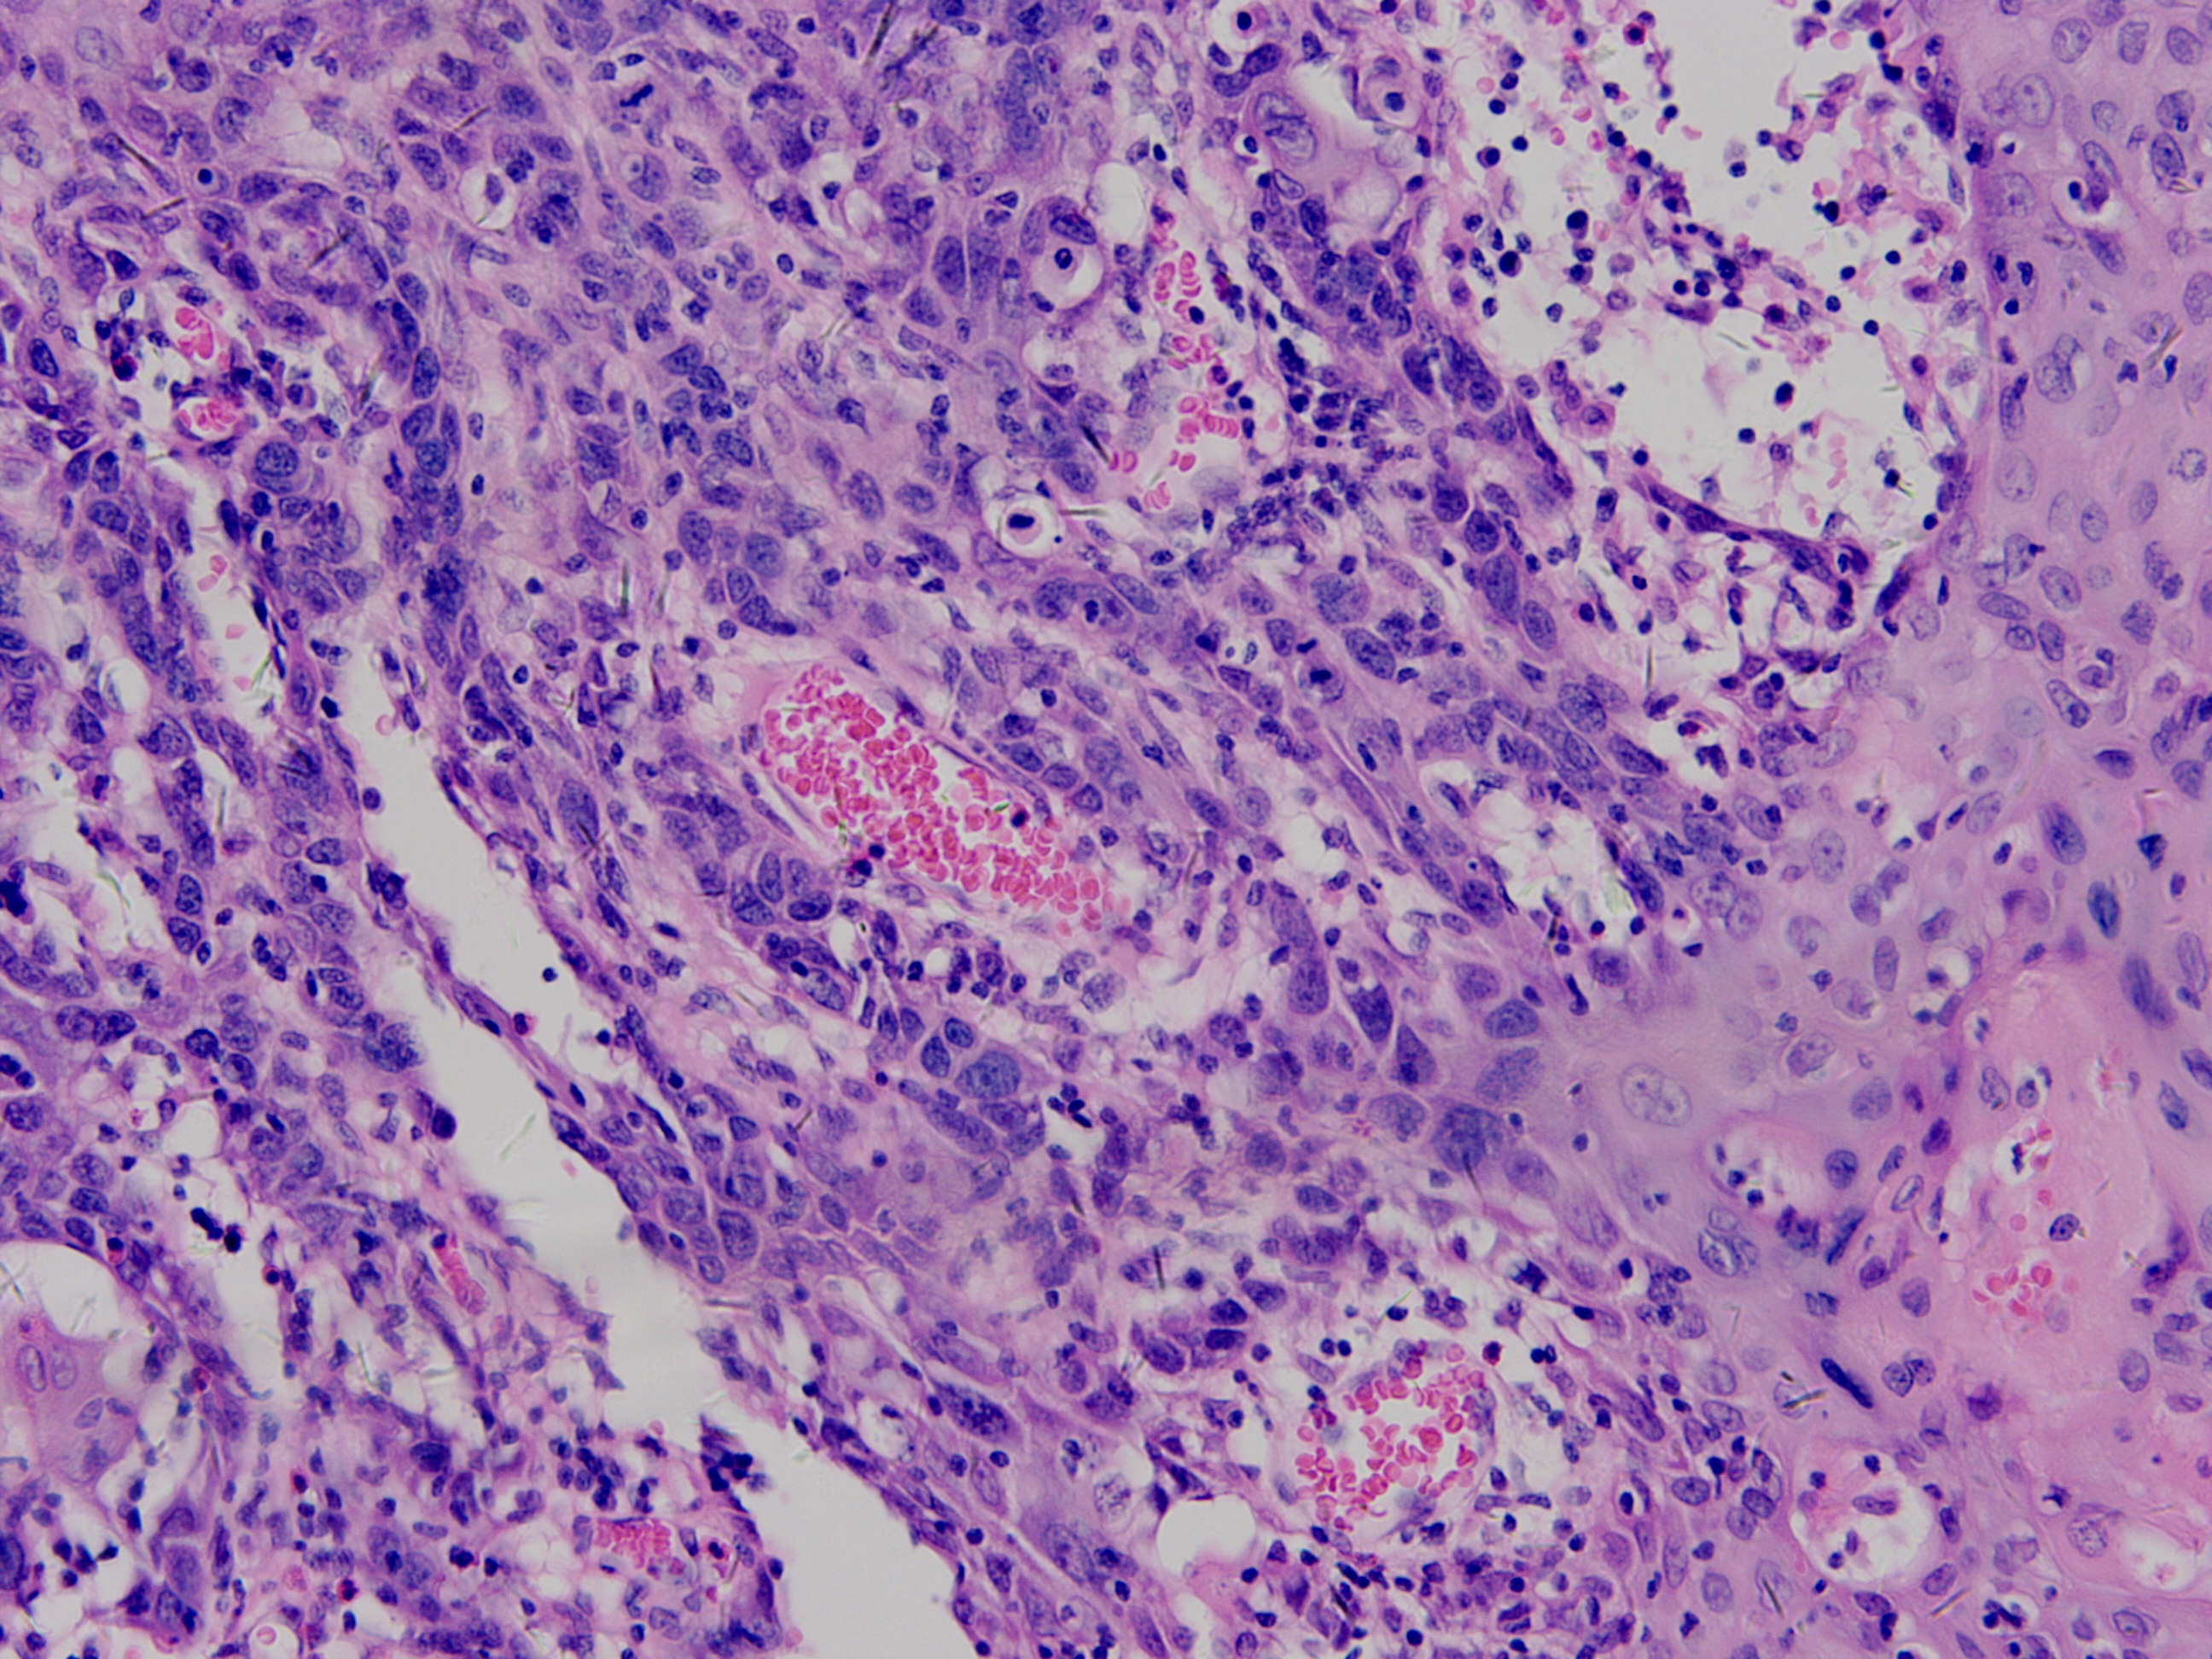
Above: ×200.
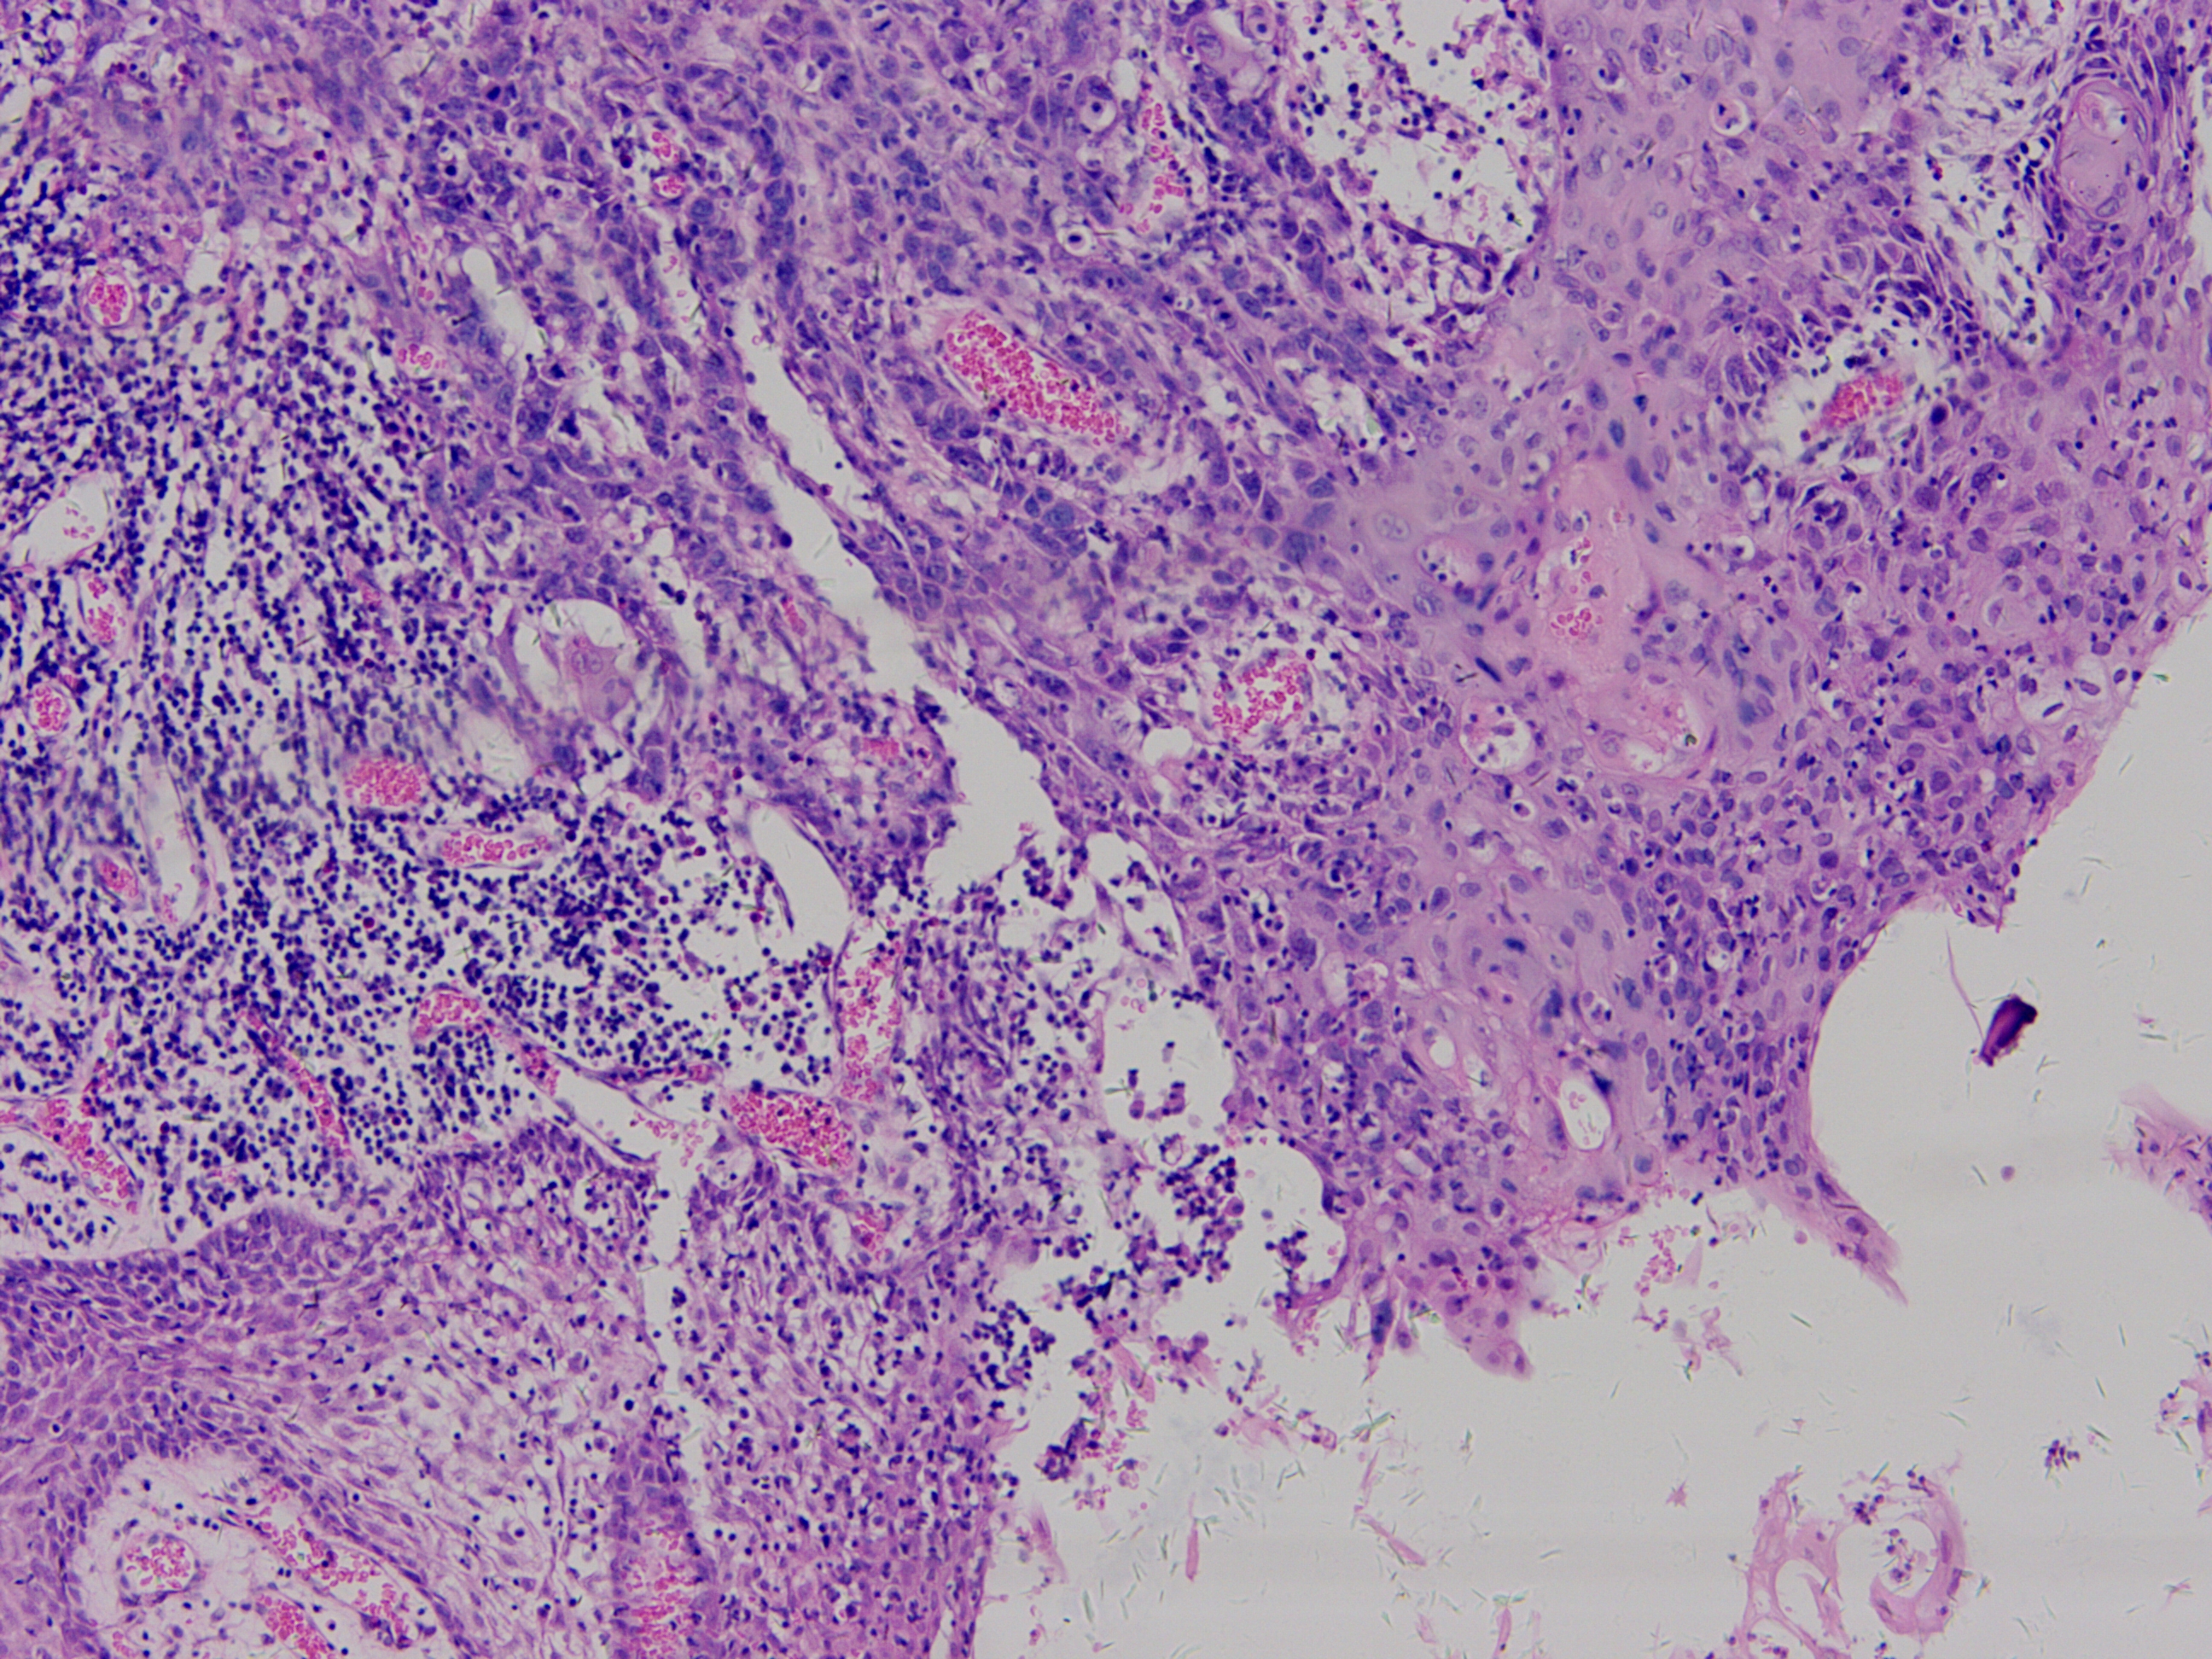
Above: ×100.
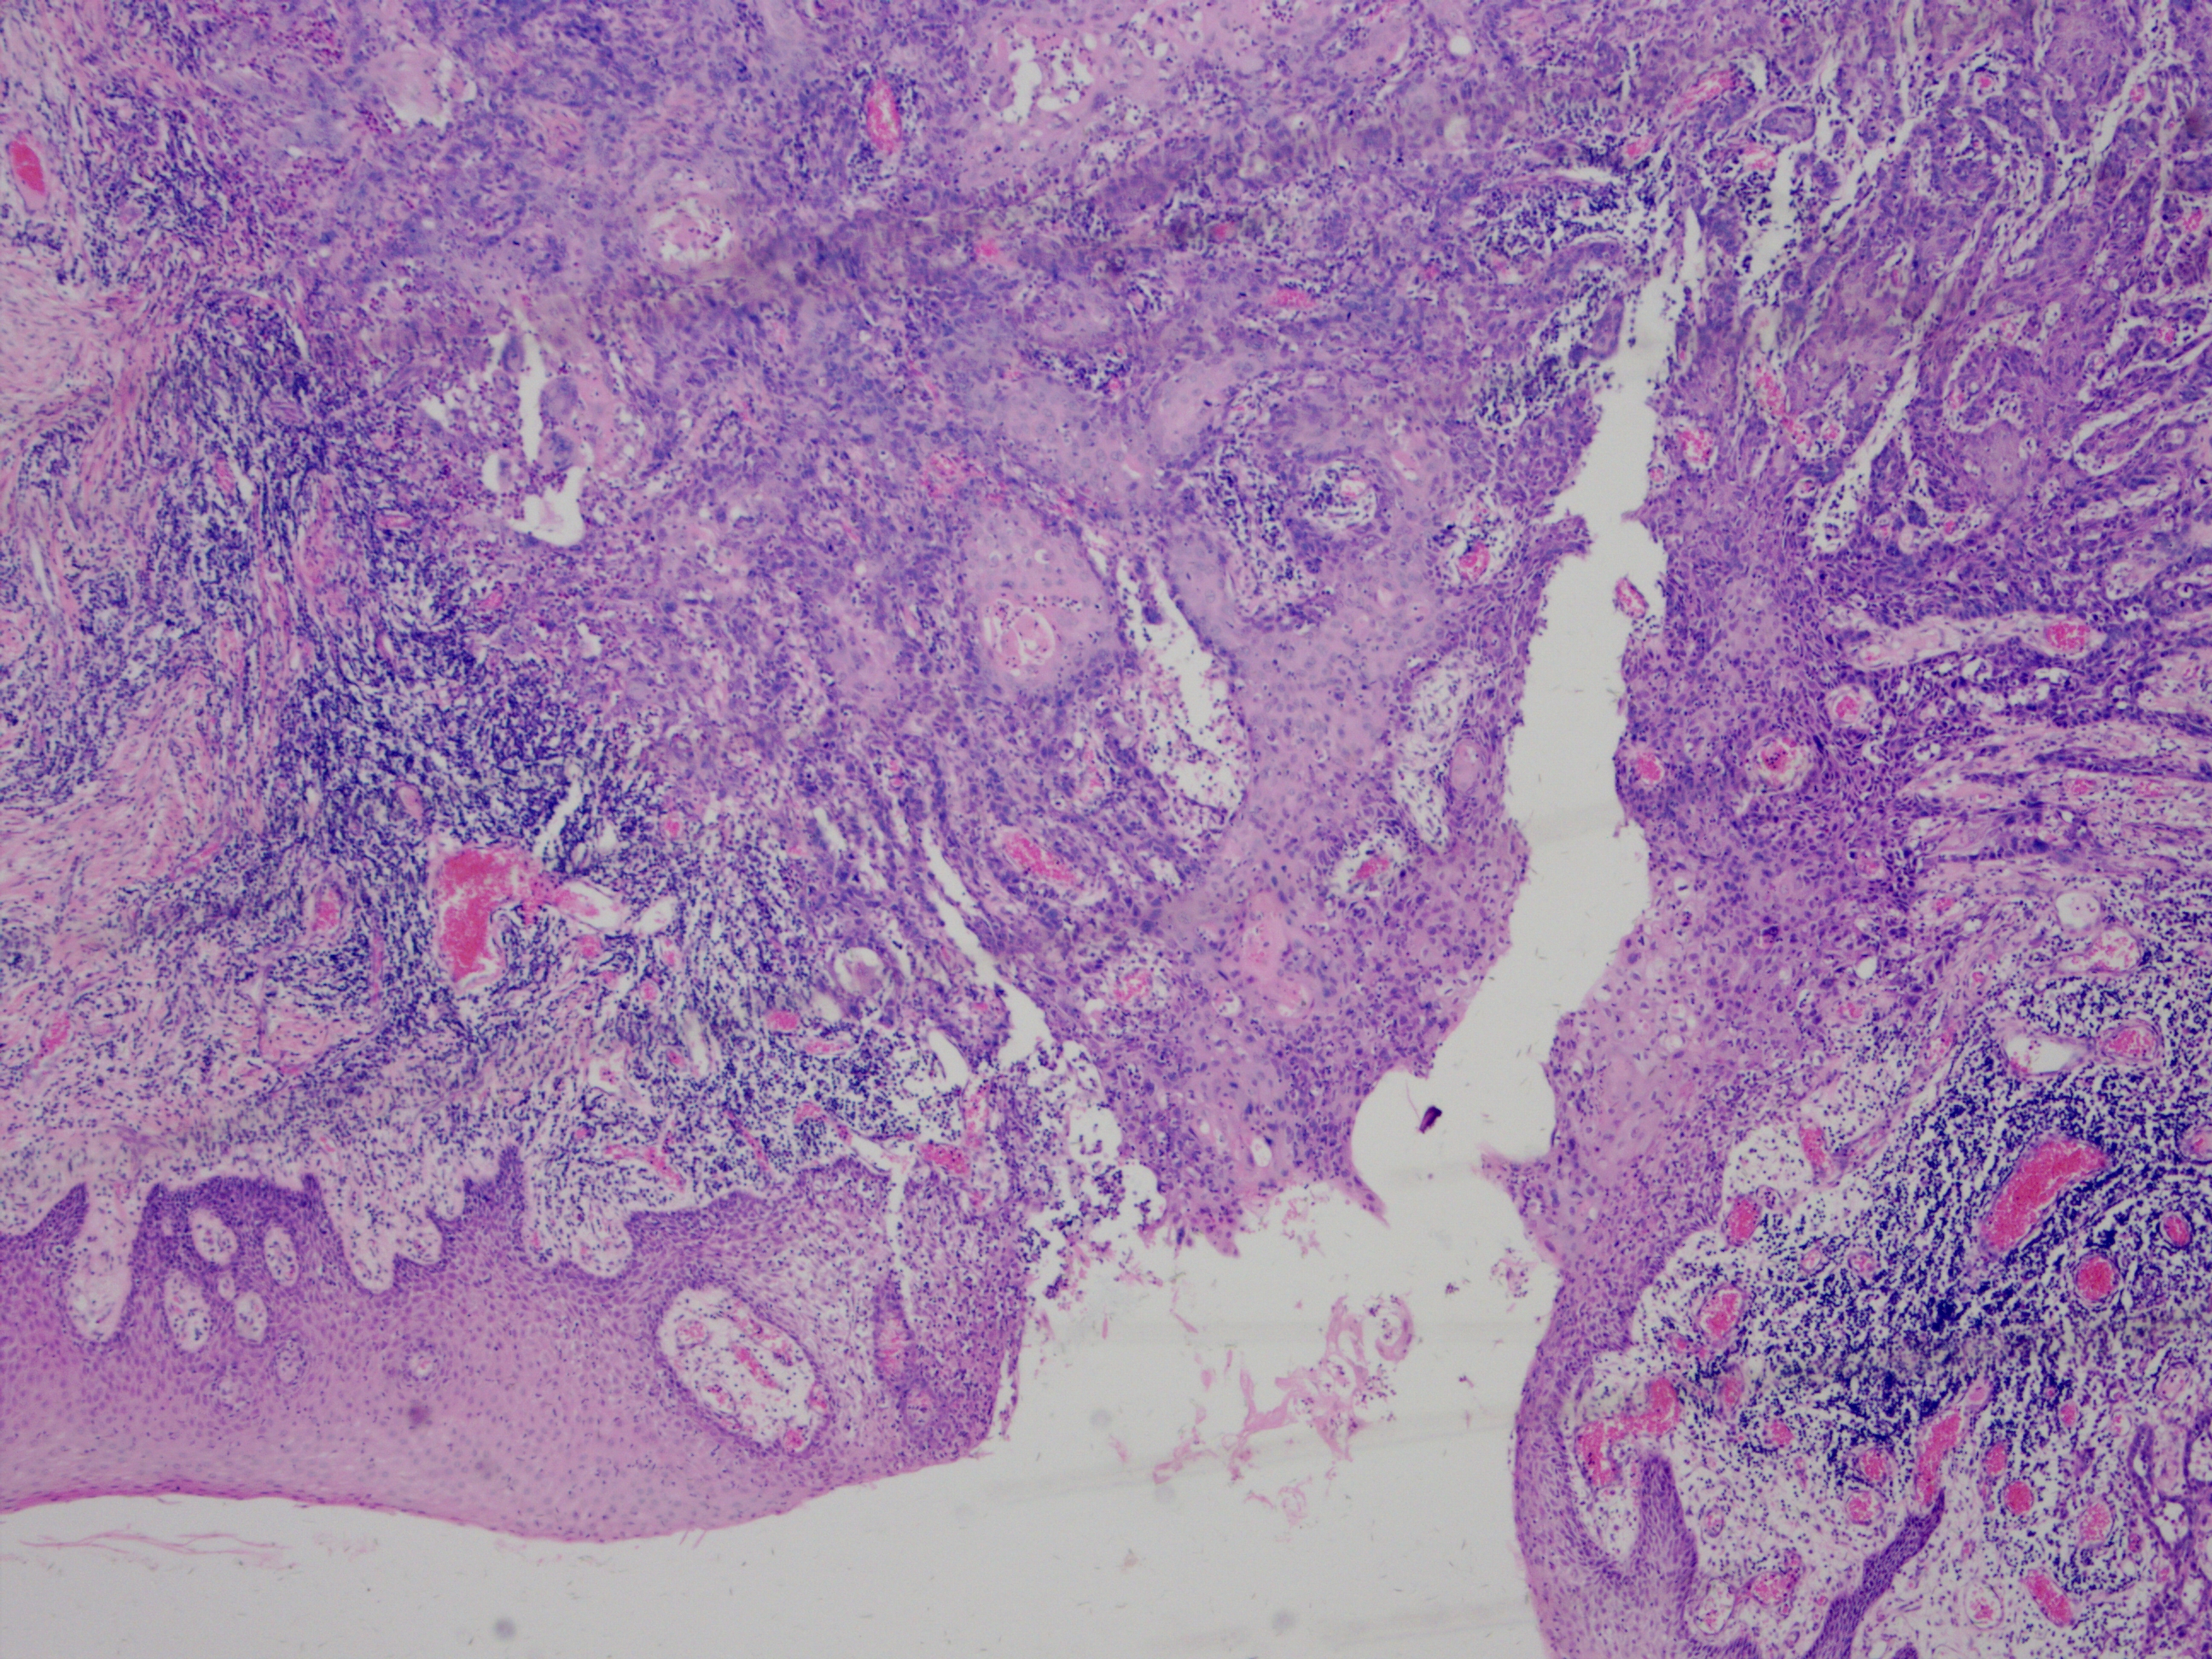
Above: ×40.
H&E section from the gingiva or jaw showing the lesion.
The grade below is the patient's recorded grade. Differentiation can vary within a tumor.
The patient's tumor was reported as squamous cell carcinoma, moderately differentiated.